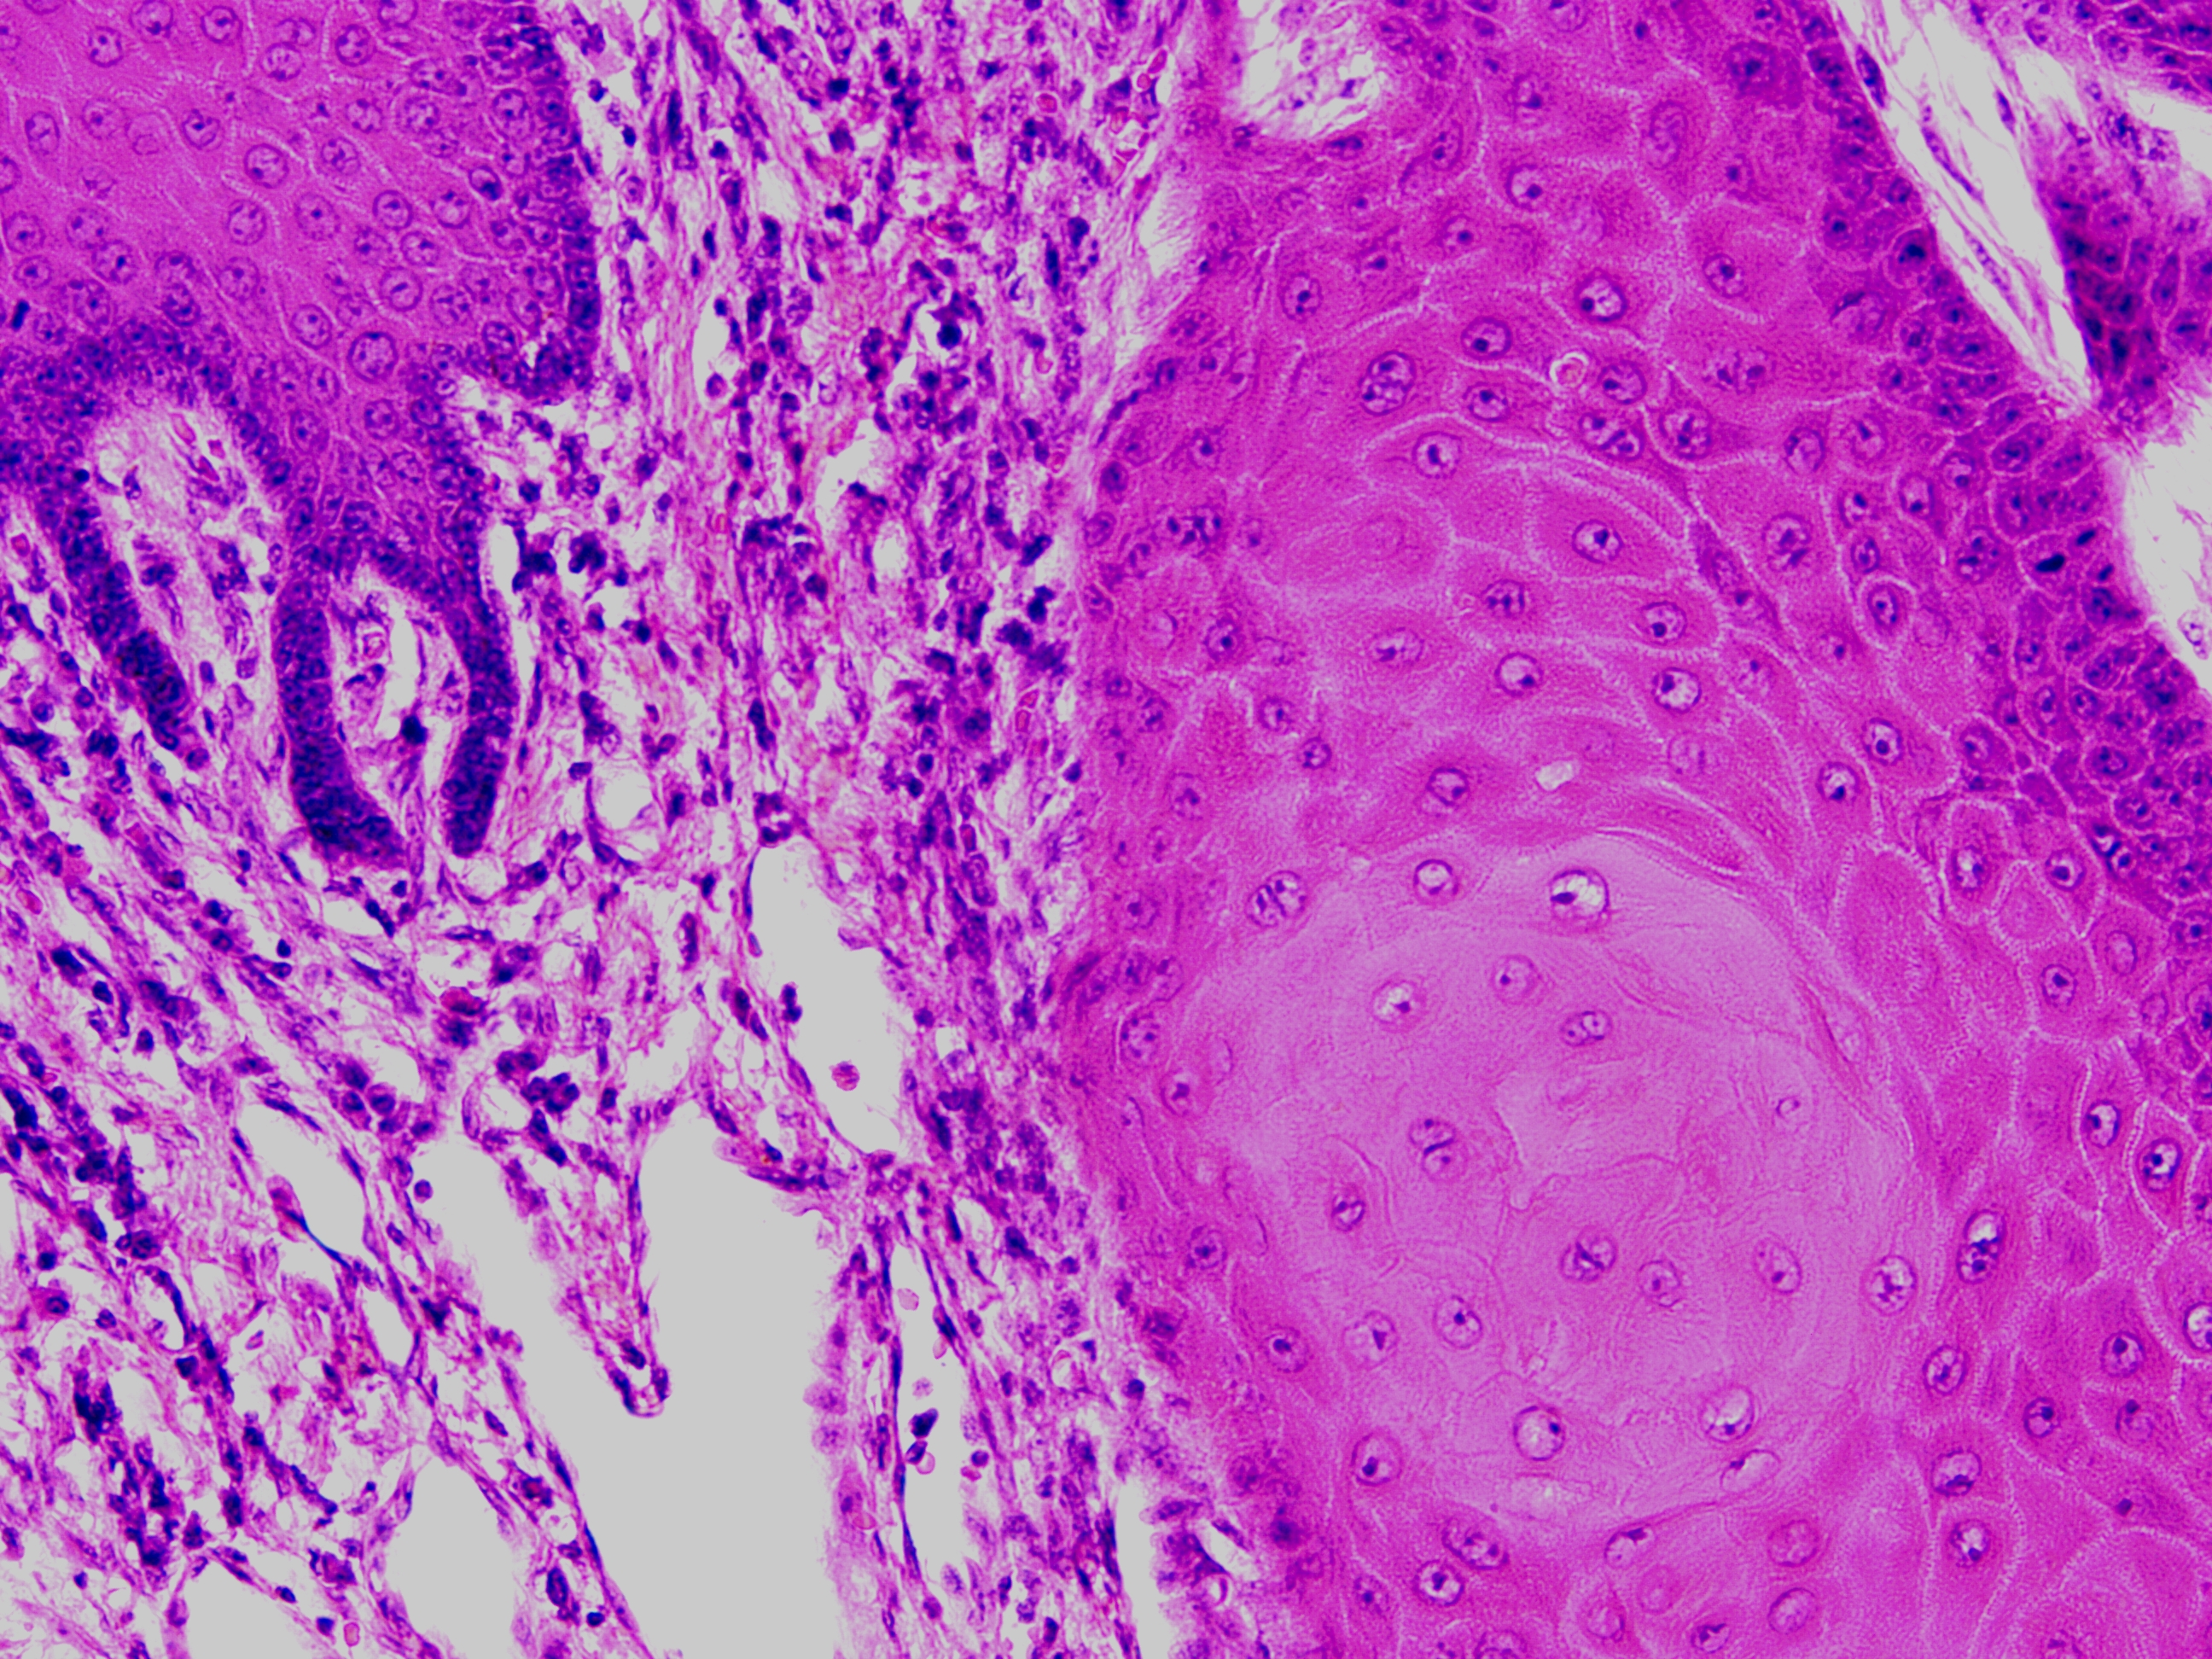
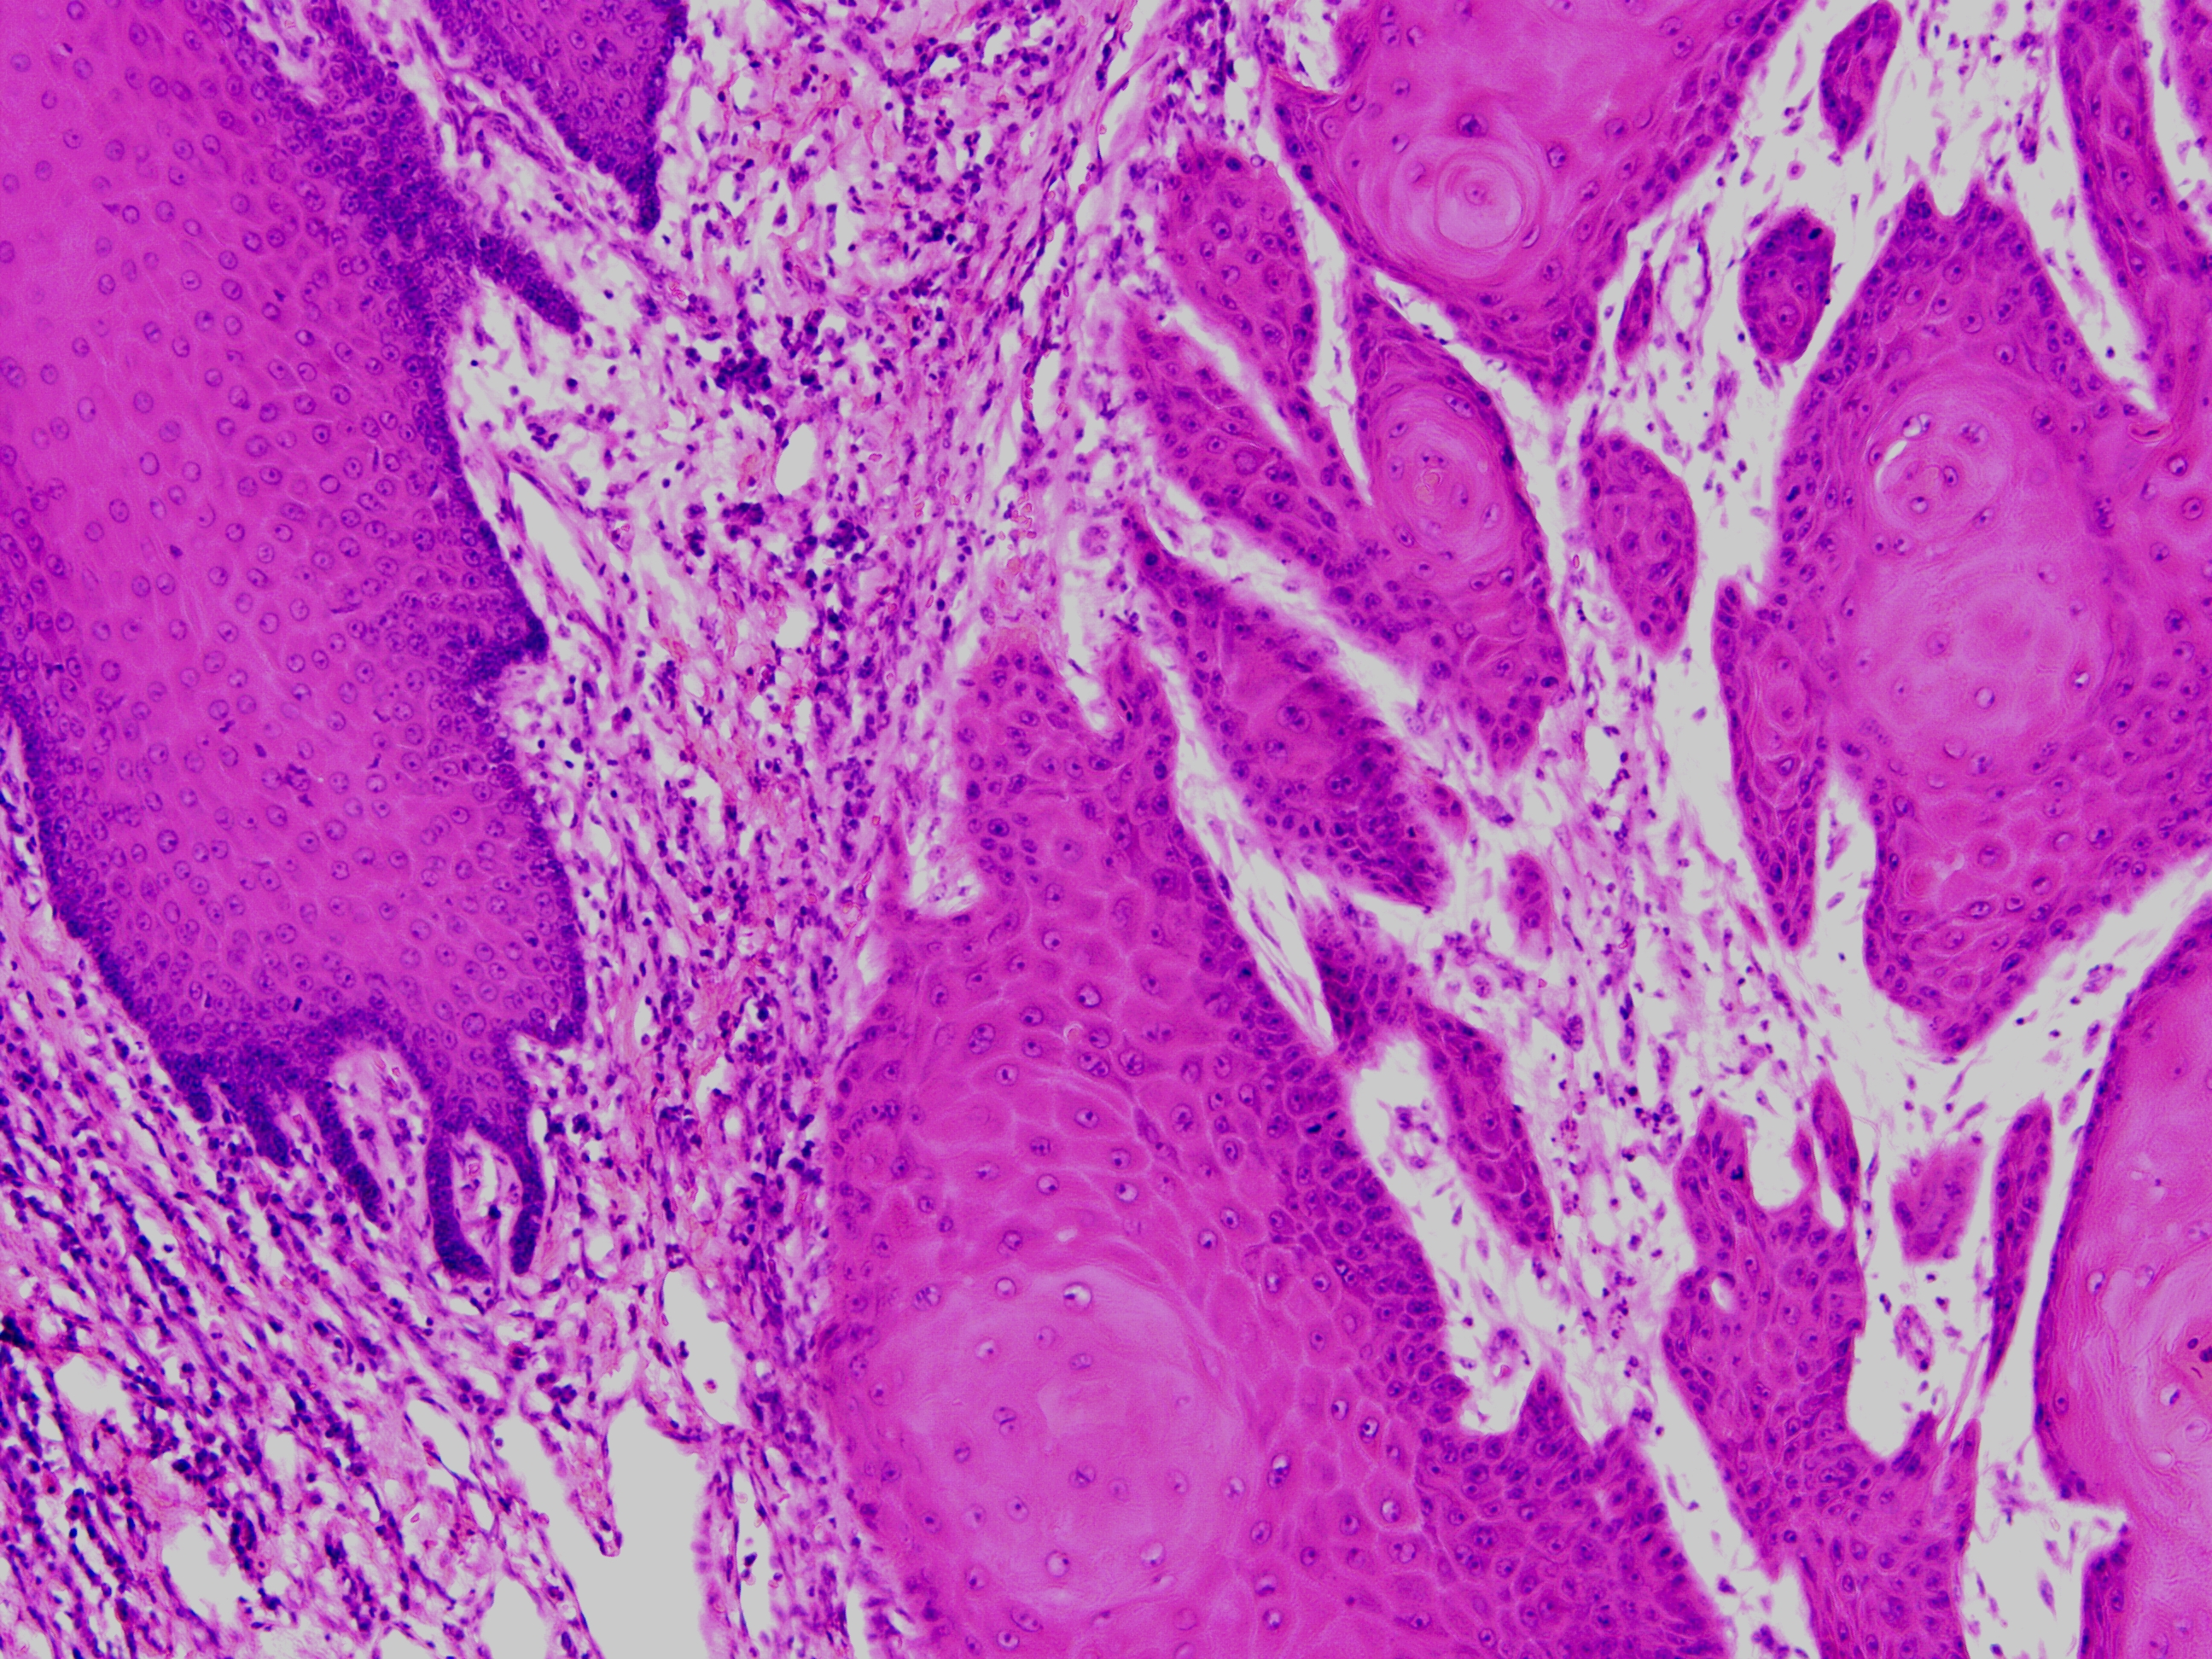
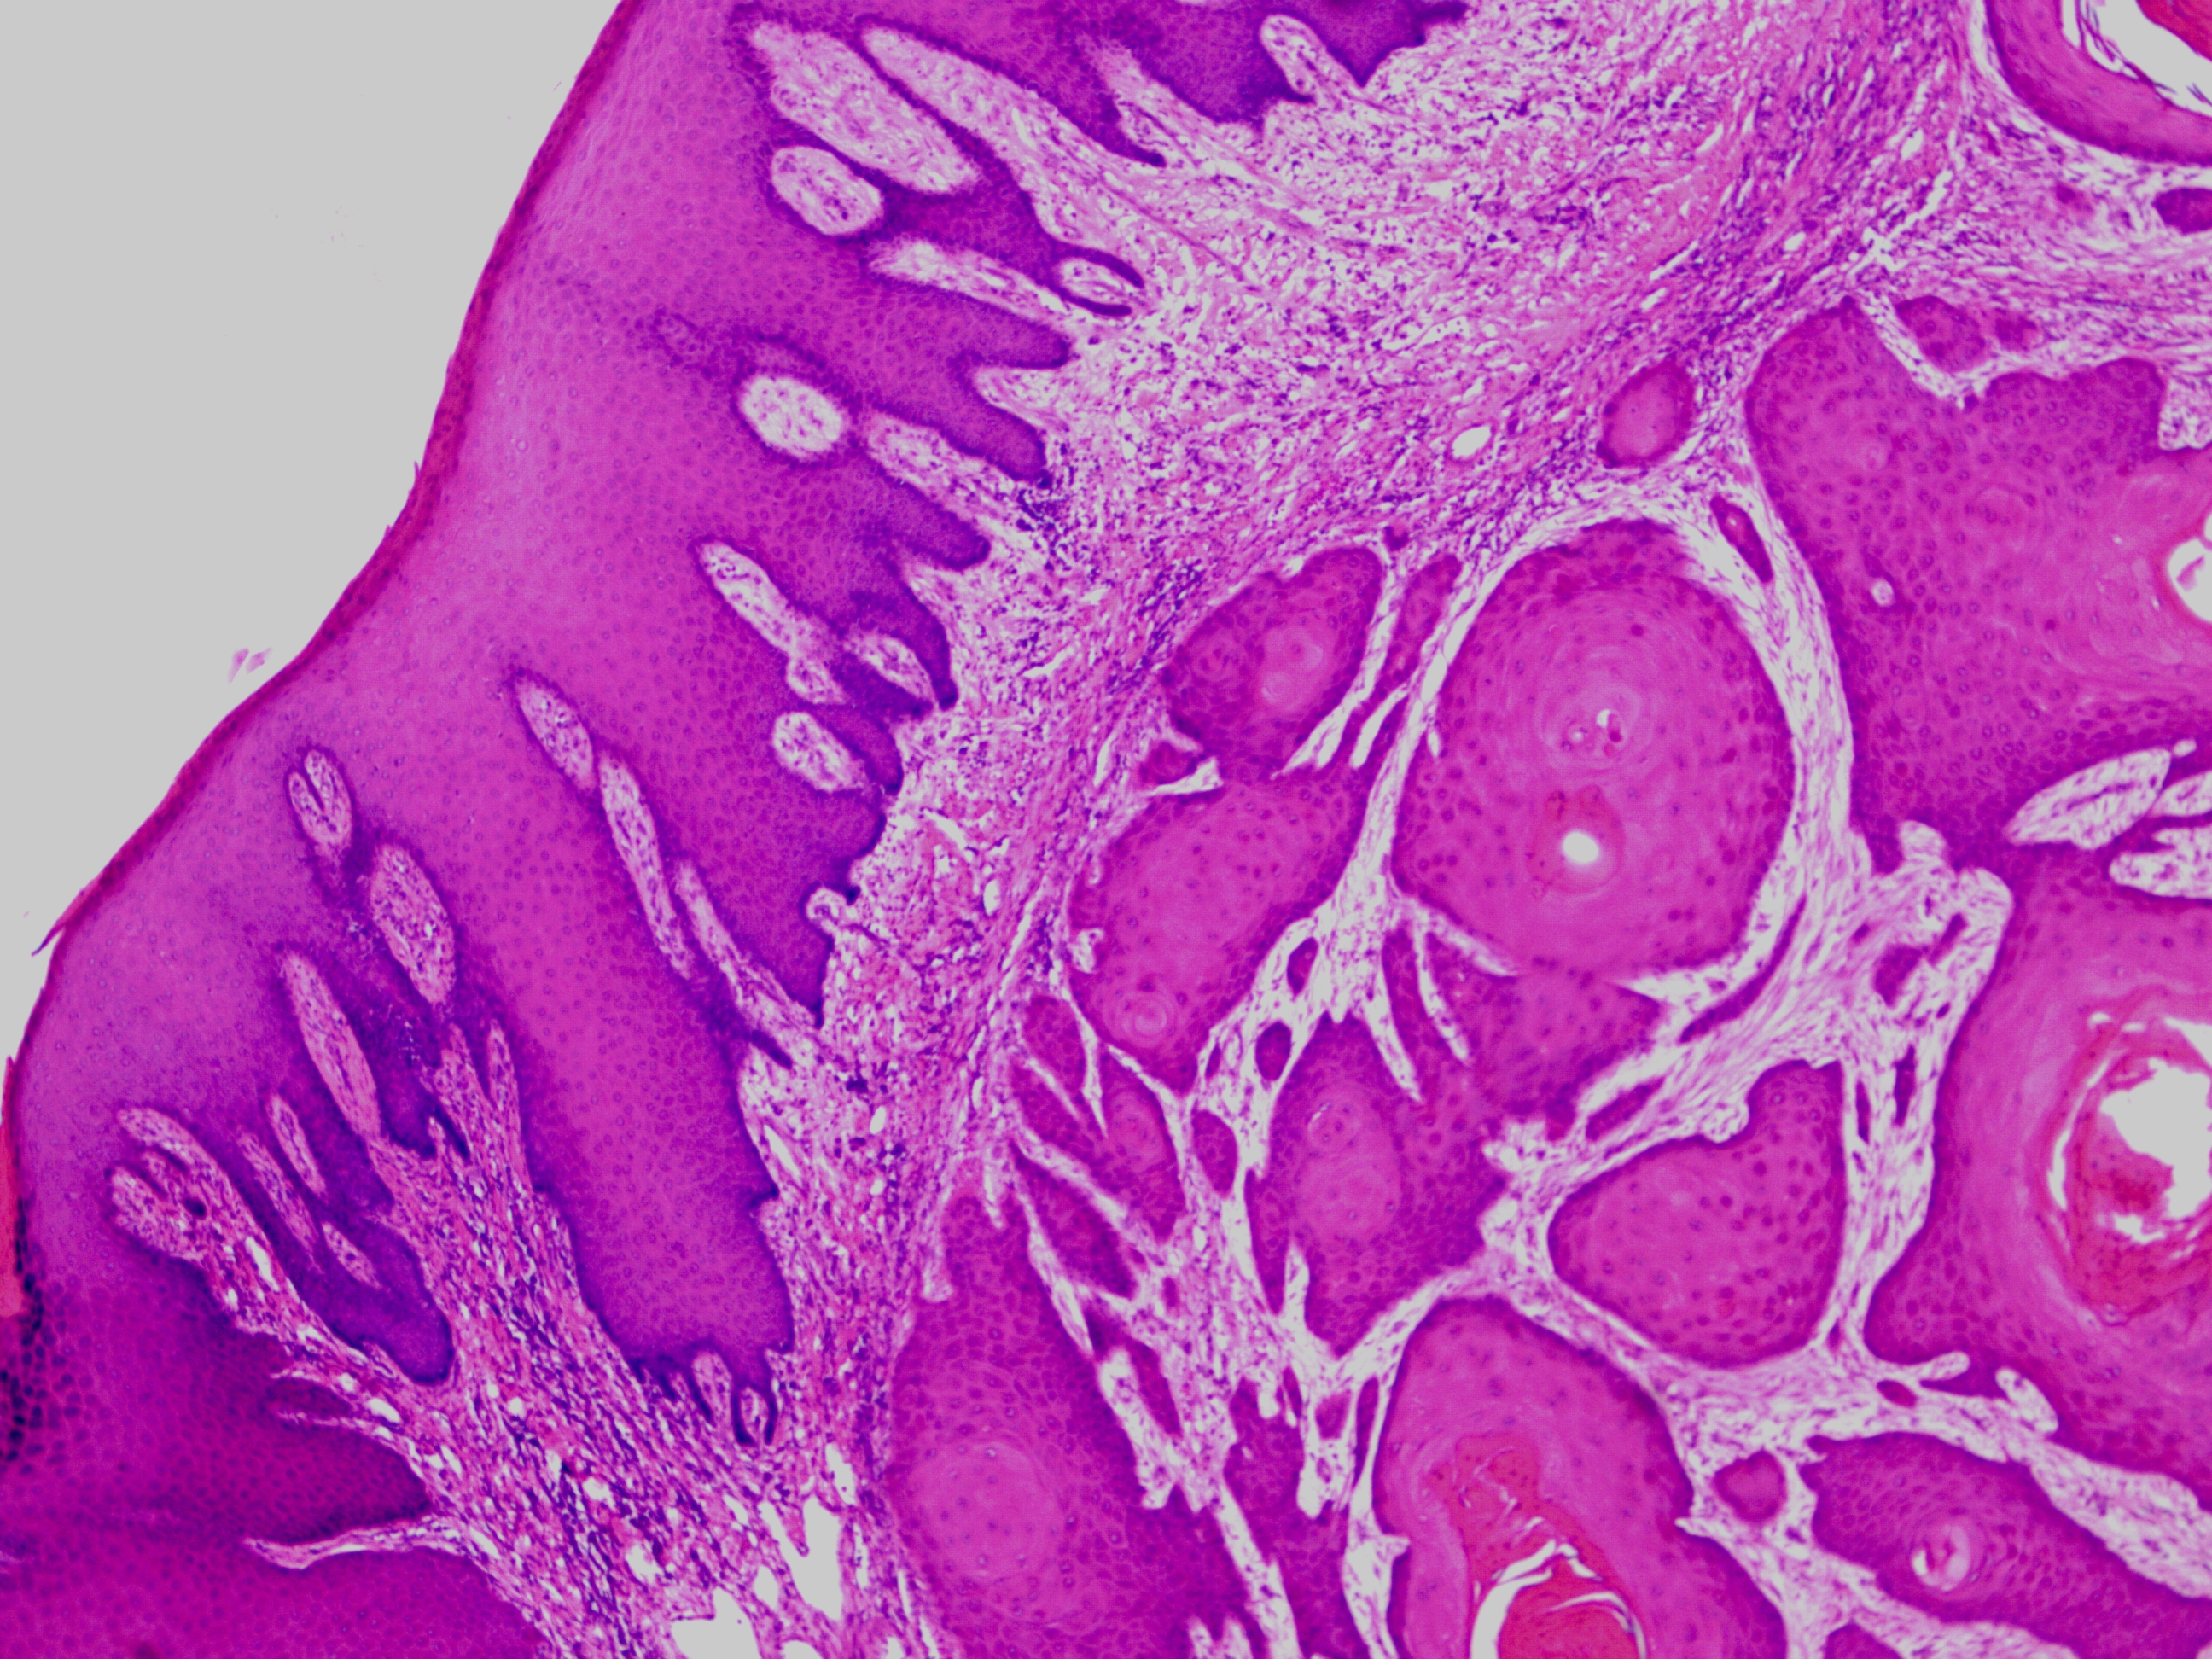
Three views of one area at original magnifications of x200, x100 and x40, in that order: a lesion removed from the gingiva or jaw, stained with H&E, showing the lesion.
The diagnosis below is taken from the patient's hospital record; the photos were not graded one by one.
The diagnosis is oral squamous cell carcinoma, well differentiated.